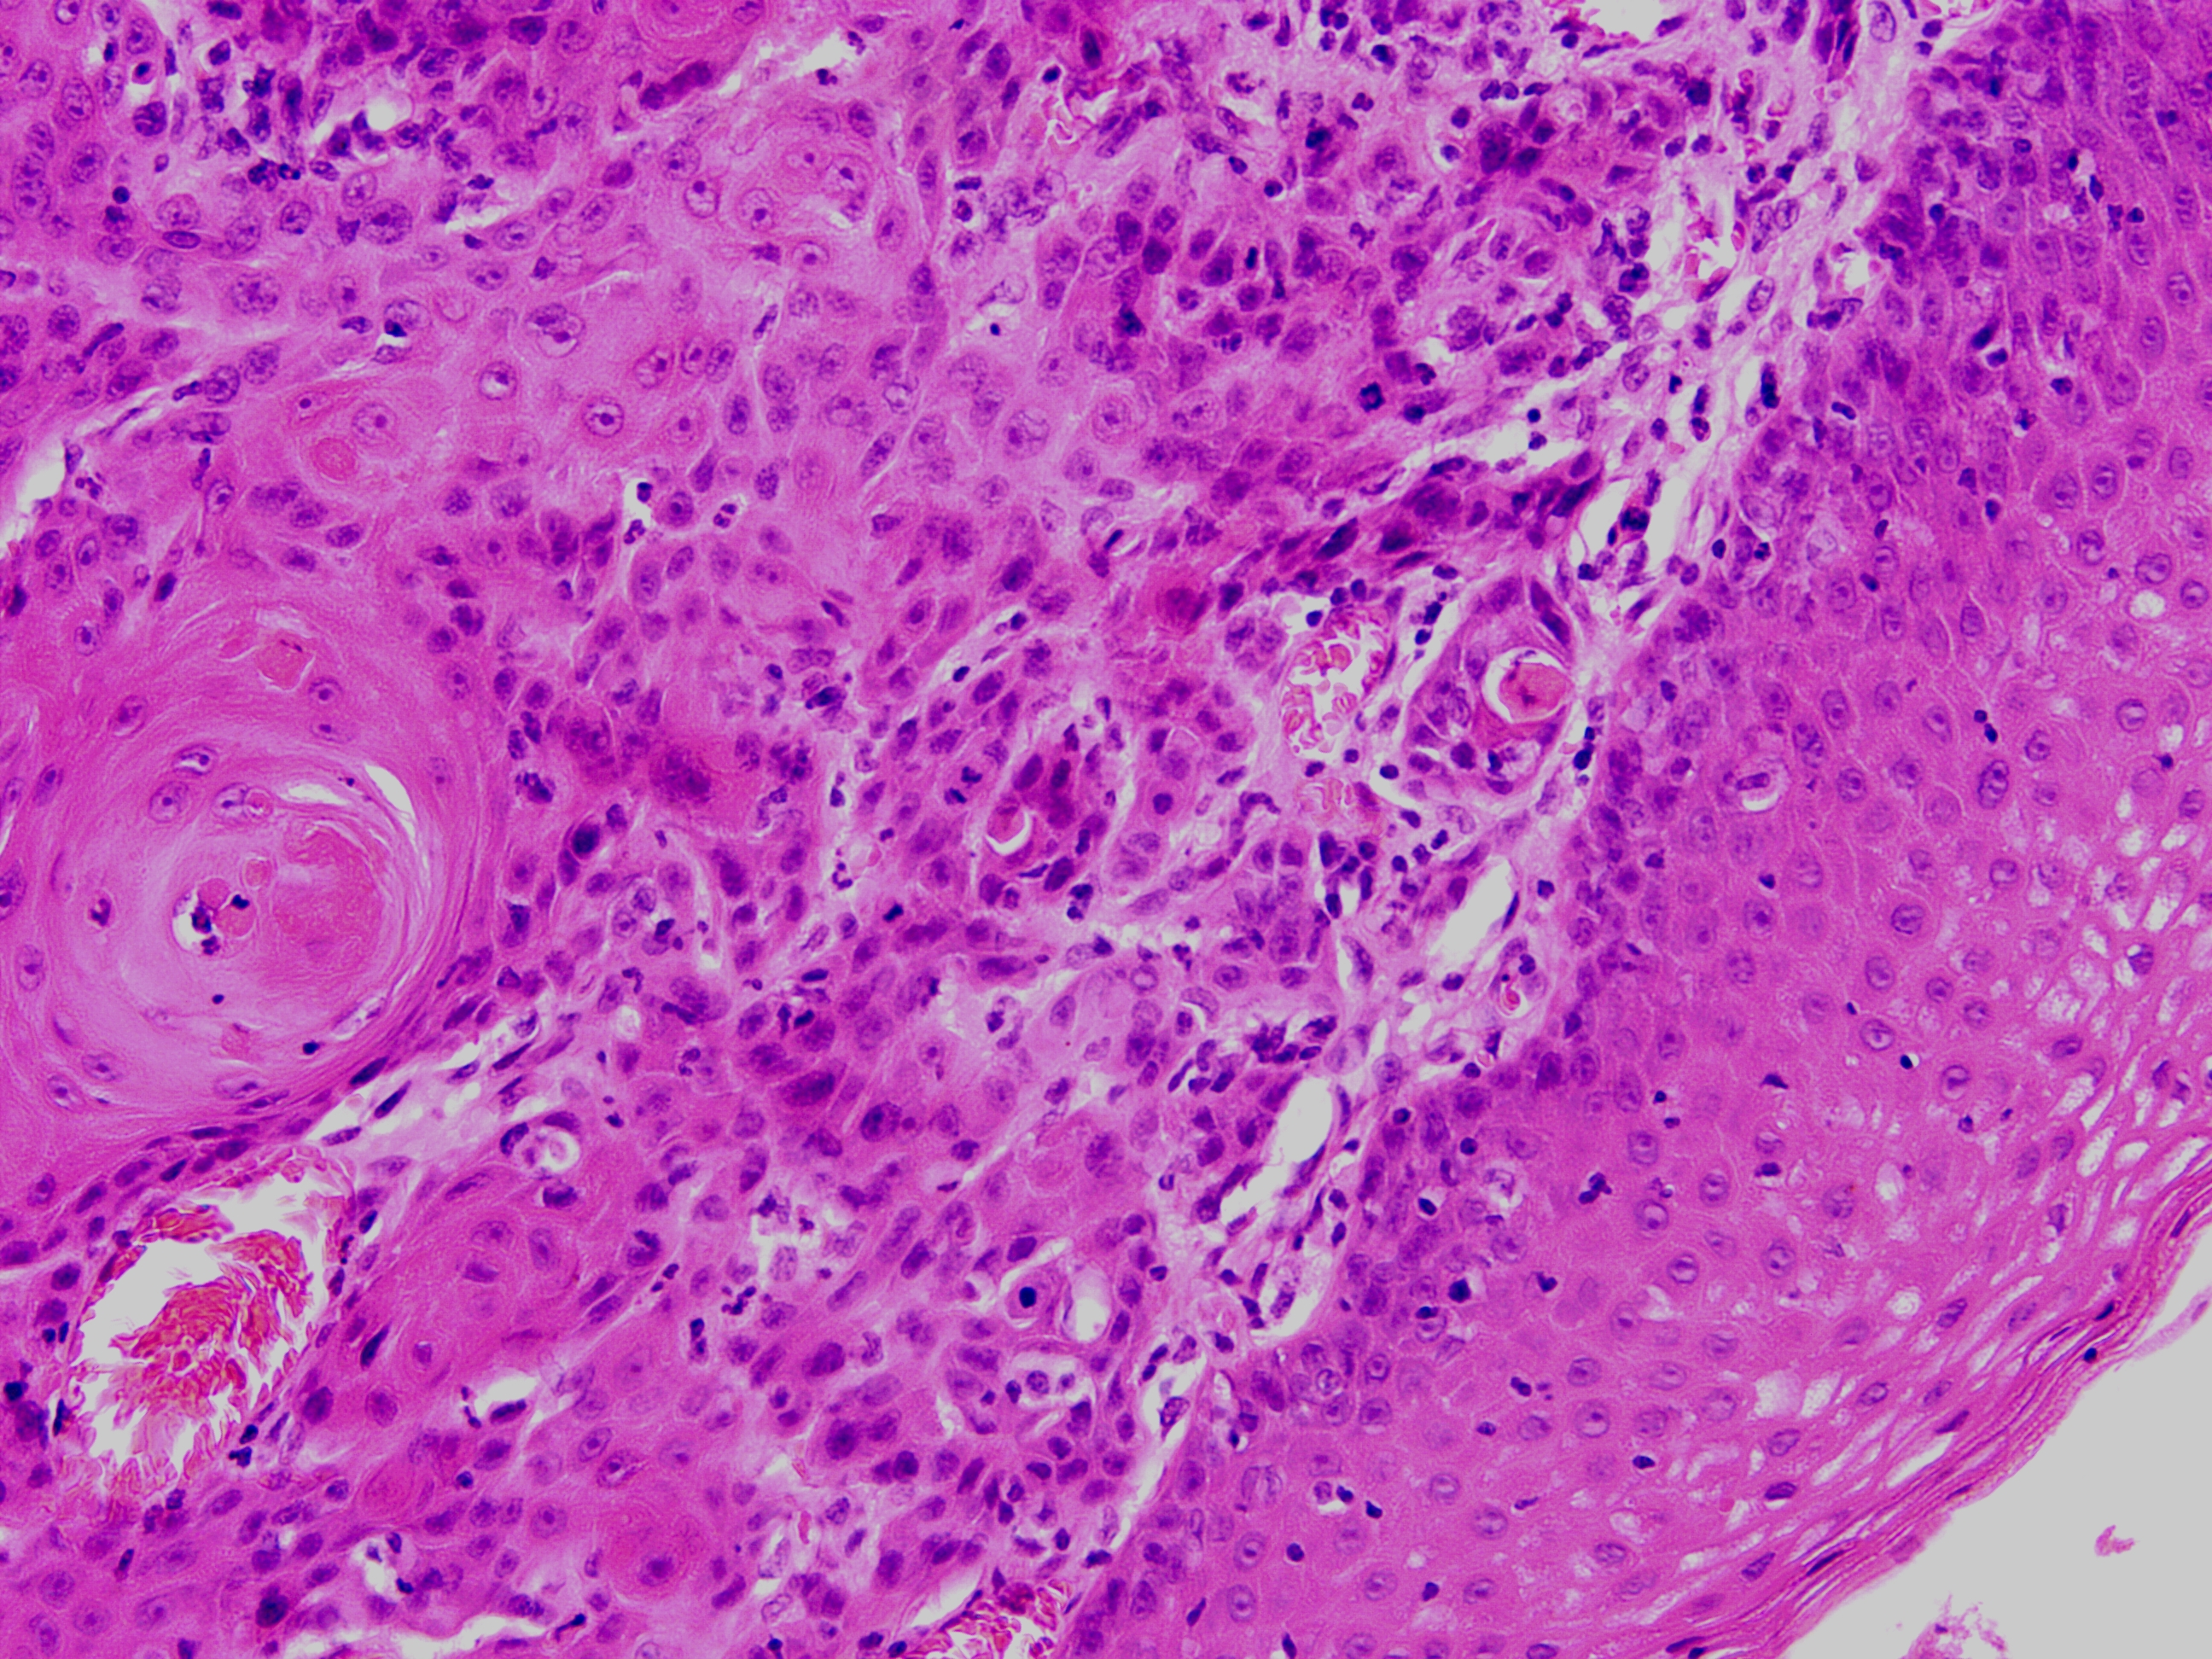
Figure 1. H&E, original magnification x200.
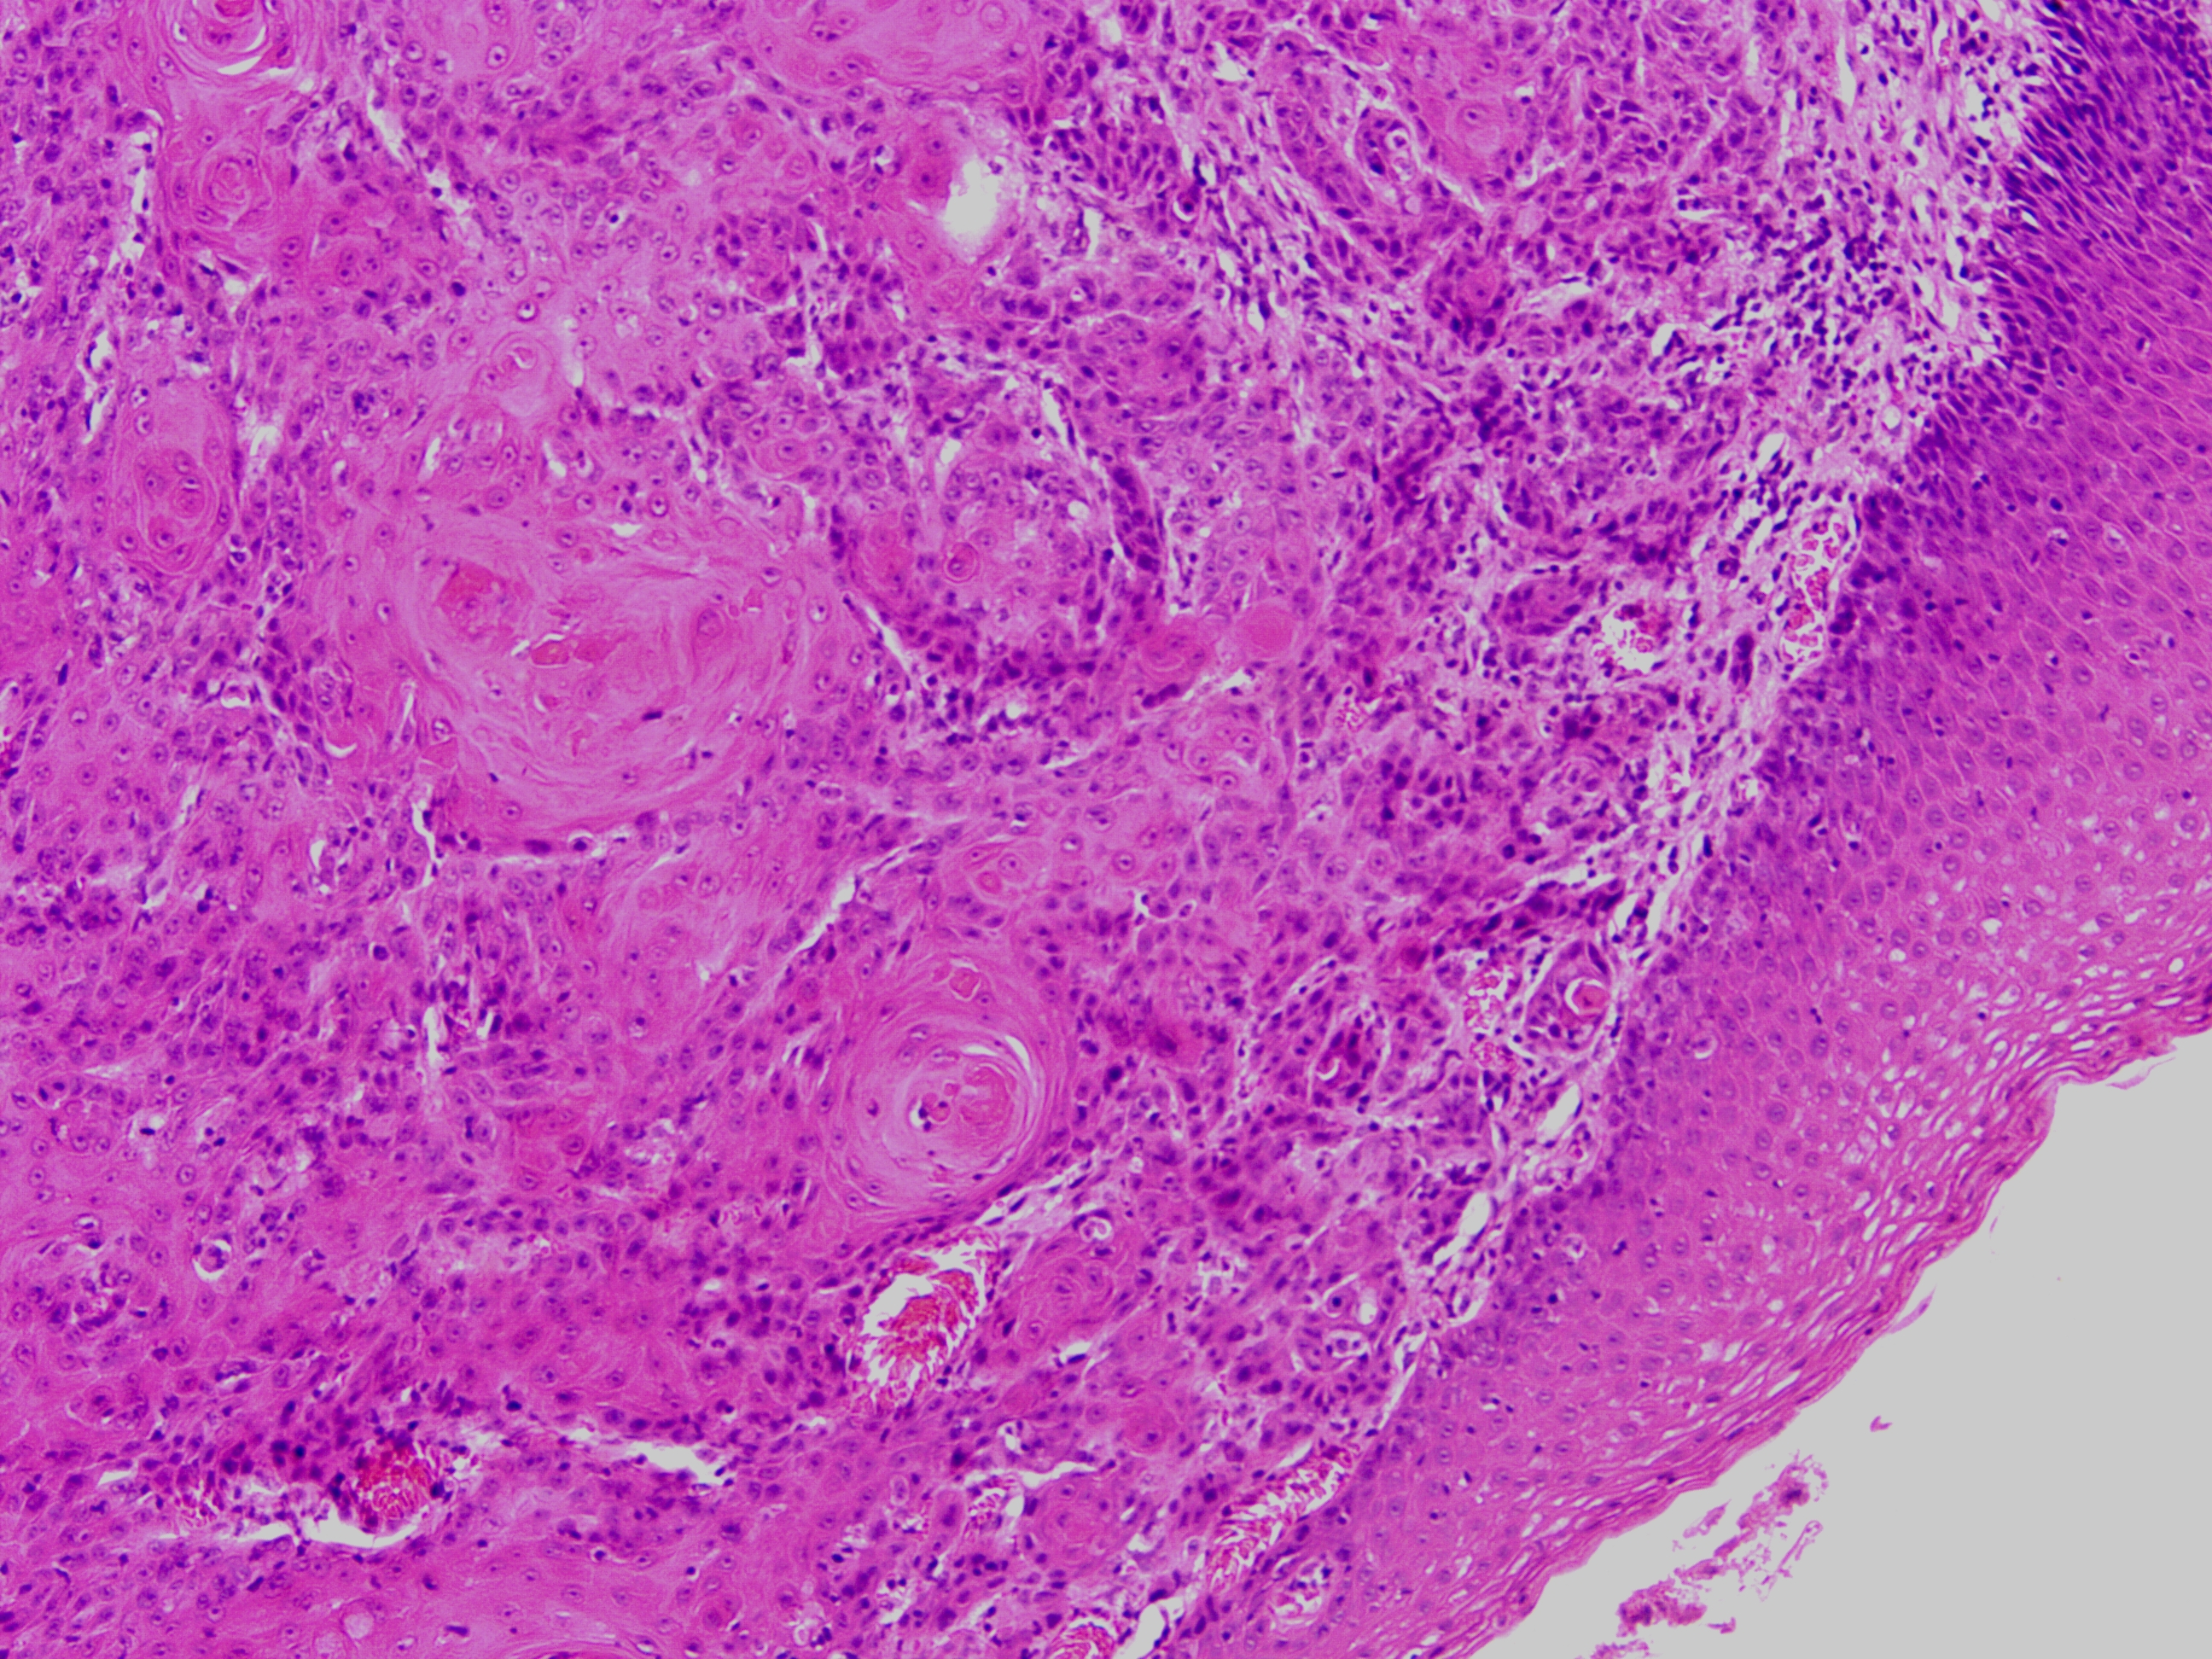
Figure 2. H&E, original magnification x100.
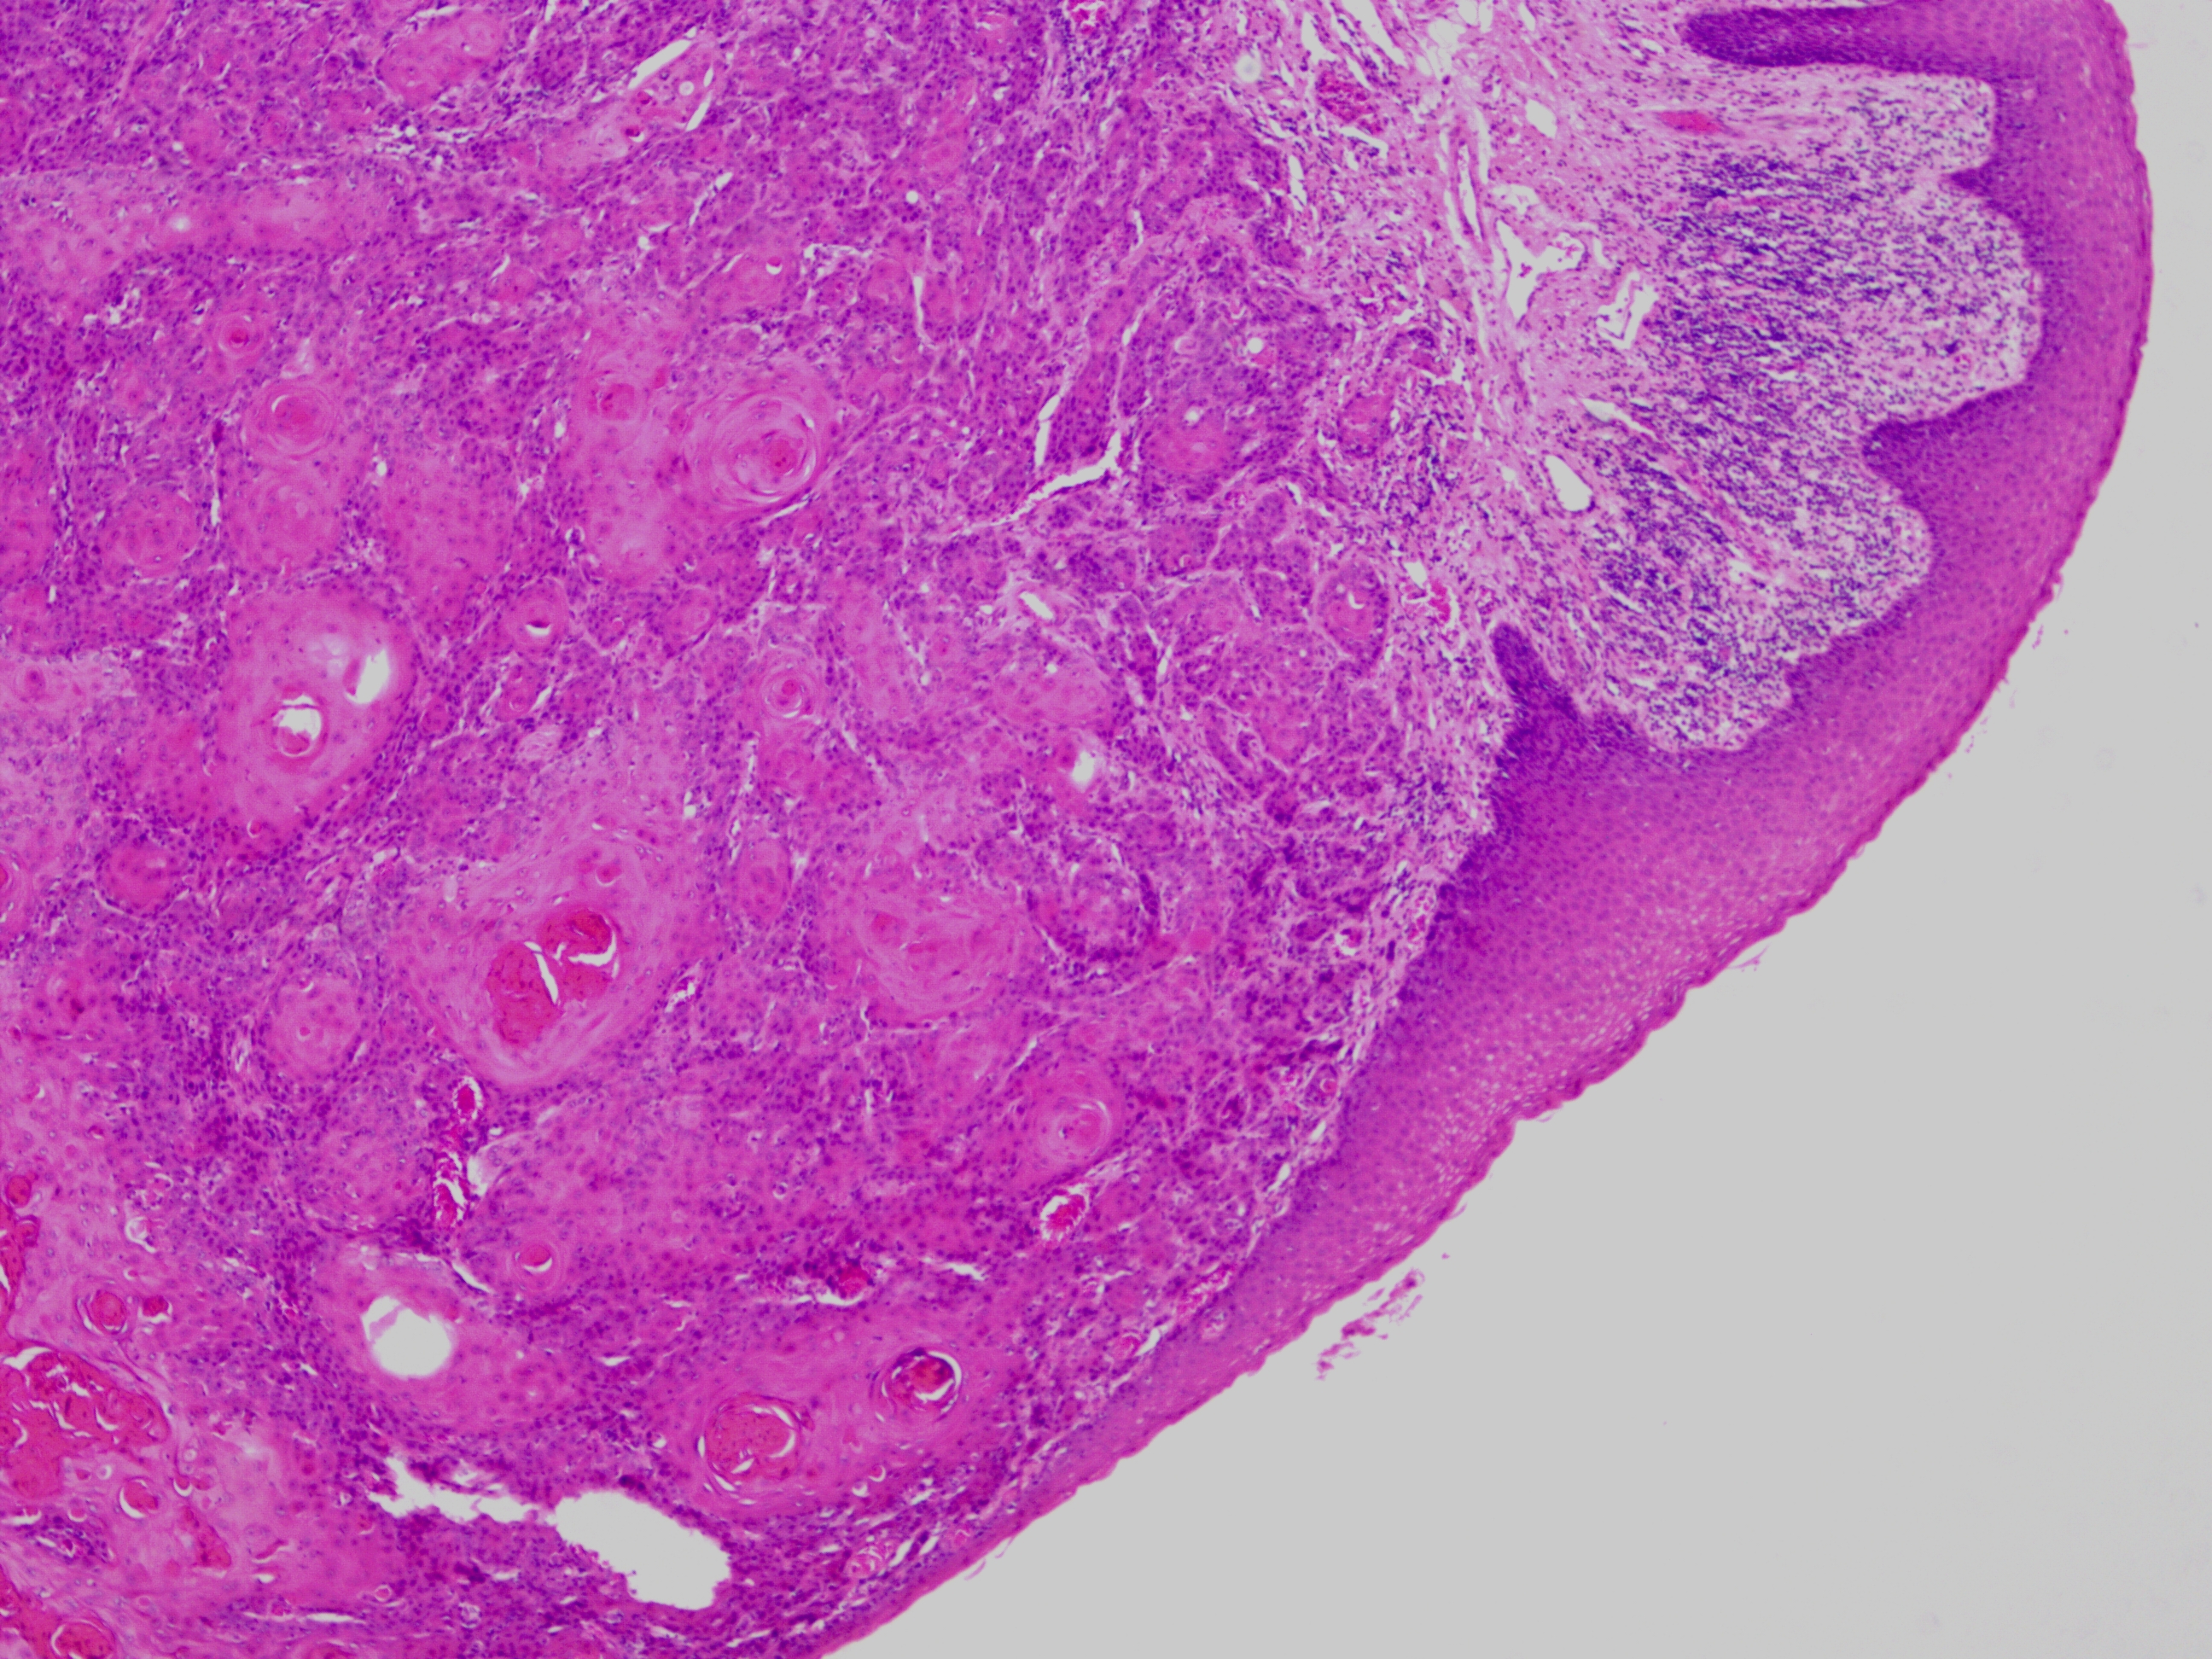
Figure 3. H&E, original magnification x40.
Hematoxylin and eosin section from the floor of the mouth, with the lesion photographed through the microscope.
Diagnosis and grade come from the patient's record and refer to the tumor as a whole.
{
  "diagnosis": "oral squamous cell carcinoma",
  "differentiation": "moderately differentiated"
}